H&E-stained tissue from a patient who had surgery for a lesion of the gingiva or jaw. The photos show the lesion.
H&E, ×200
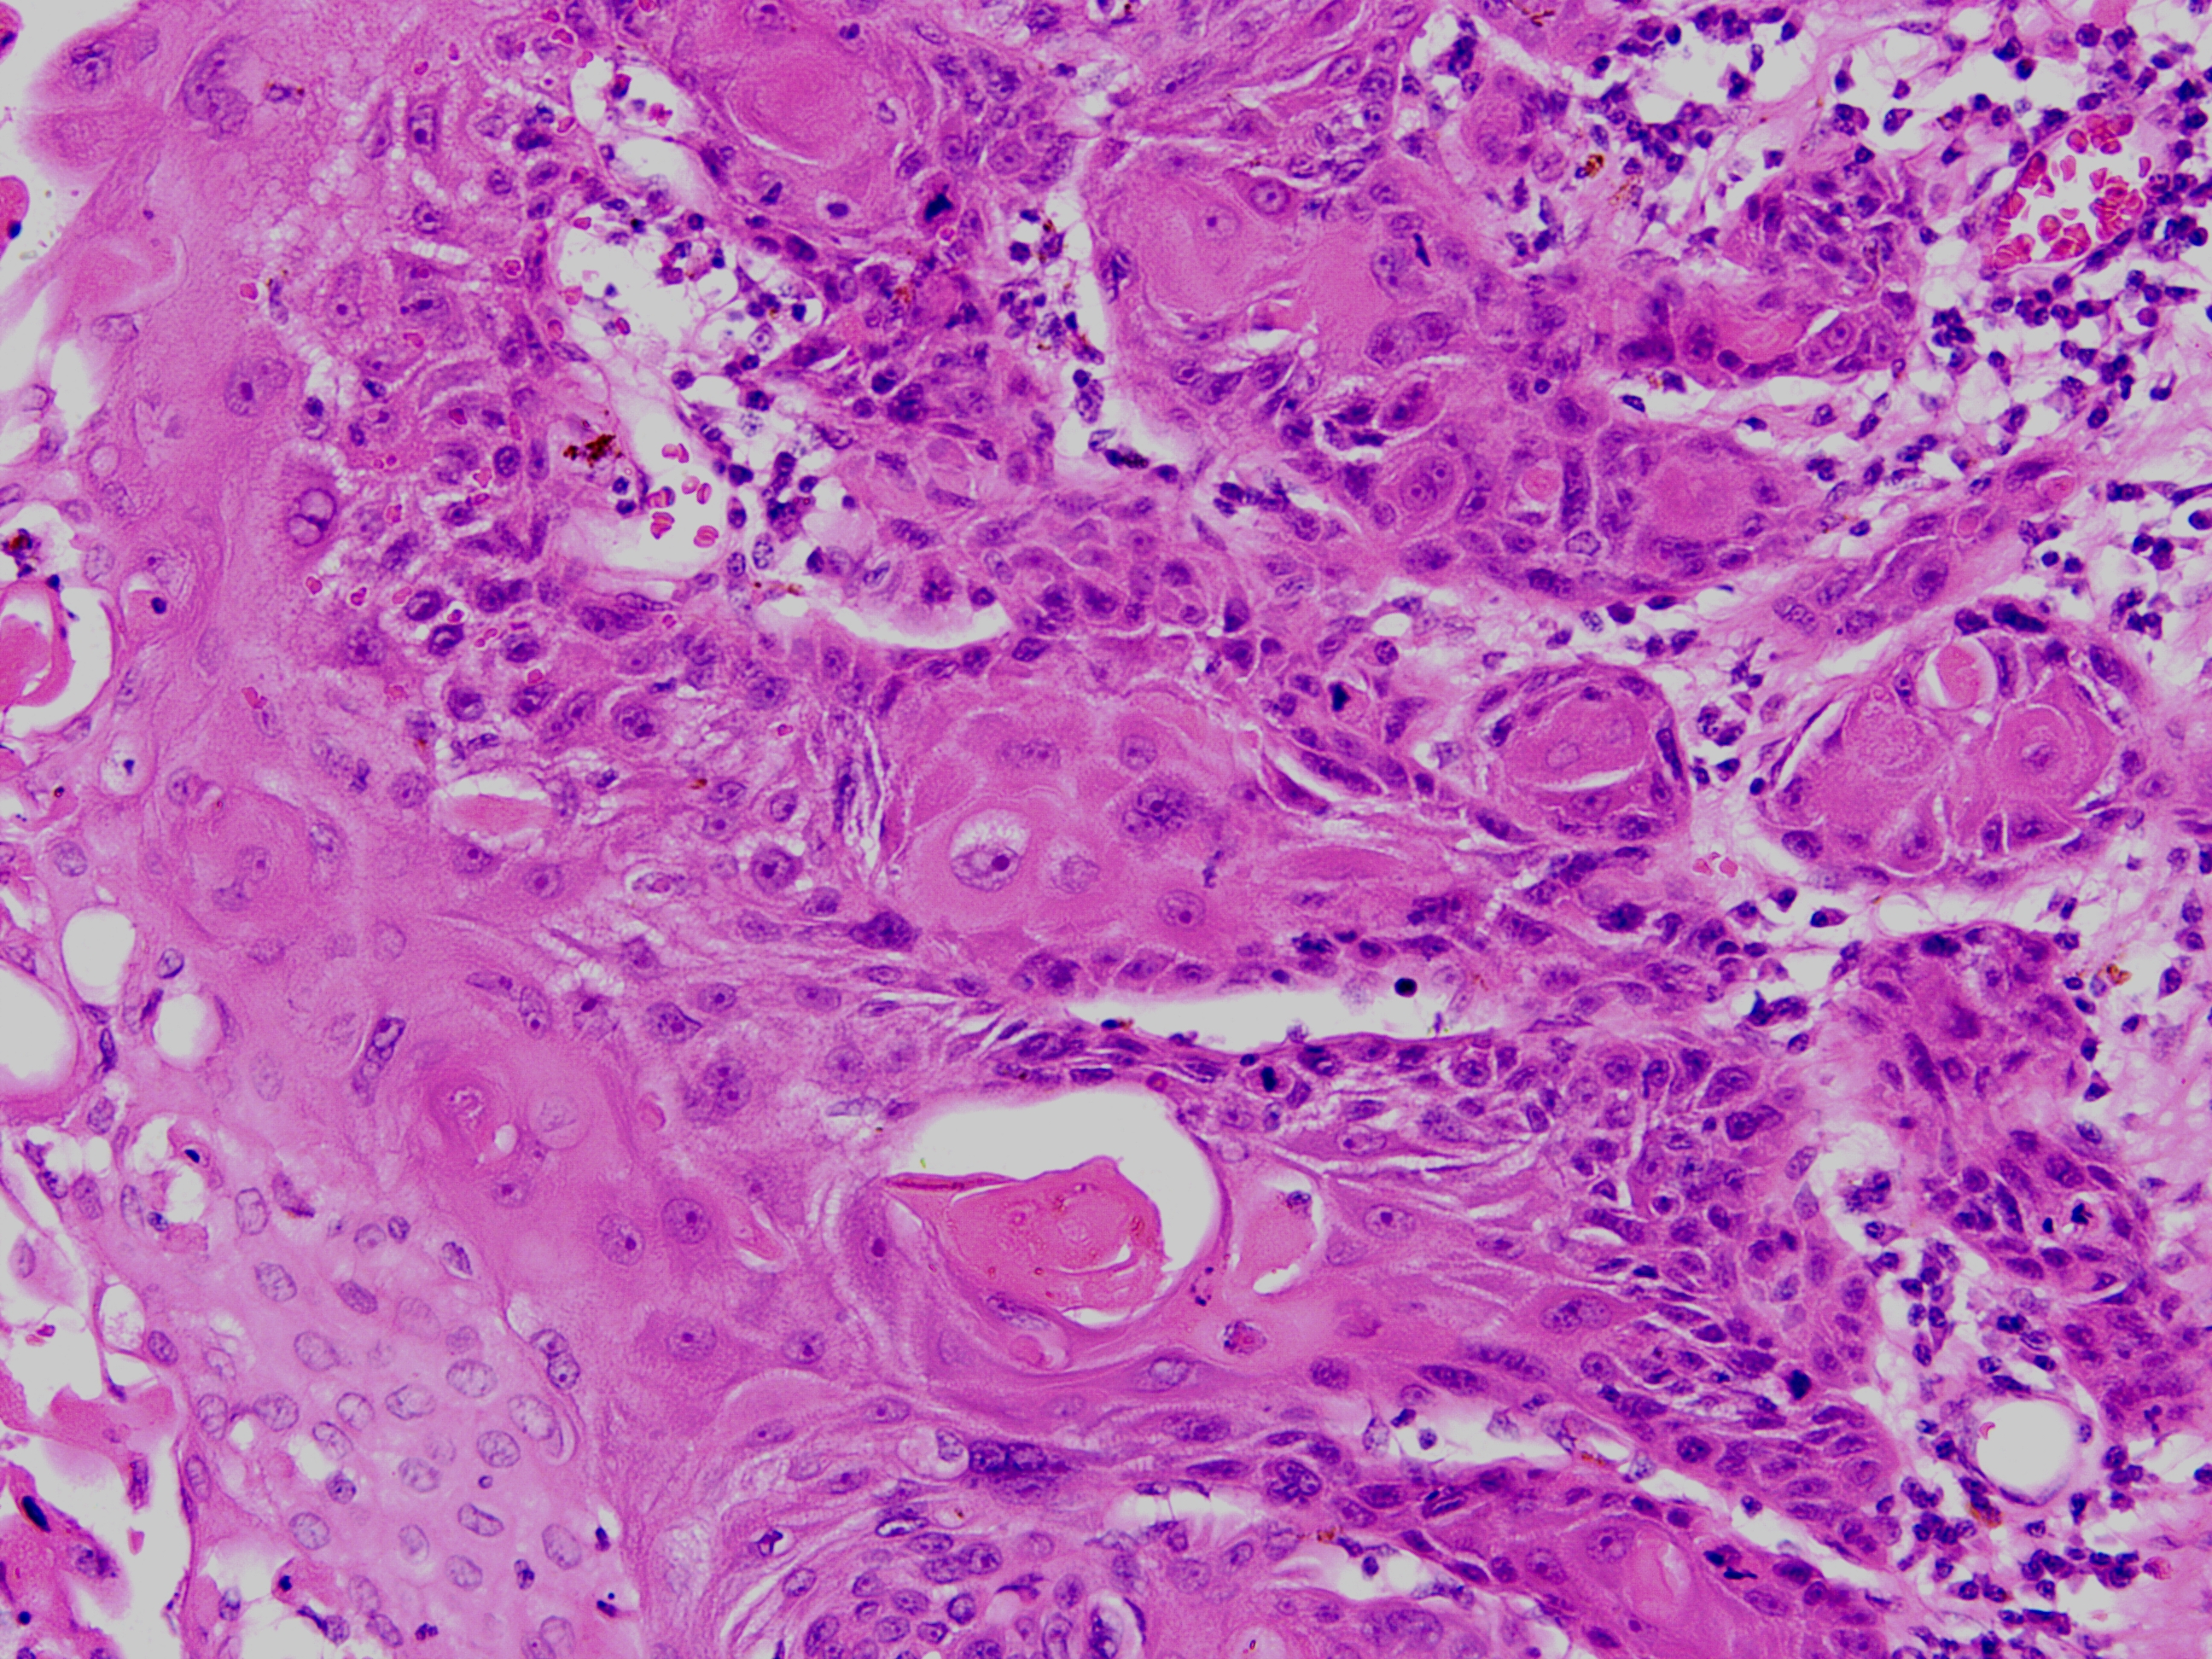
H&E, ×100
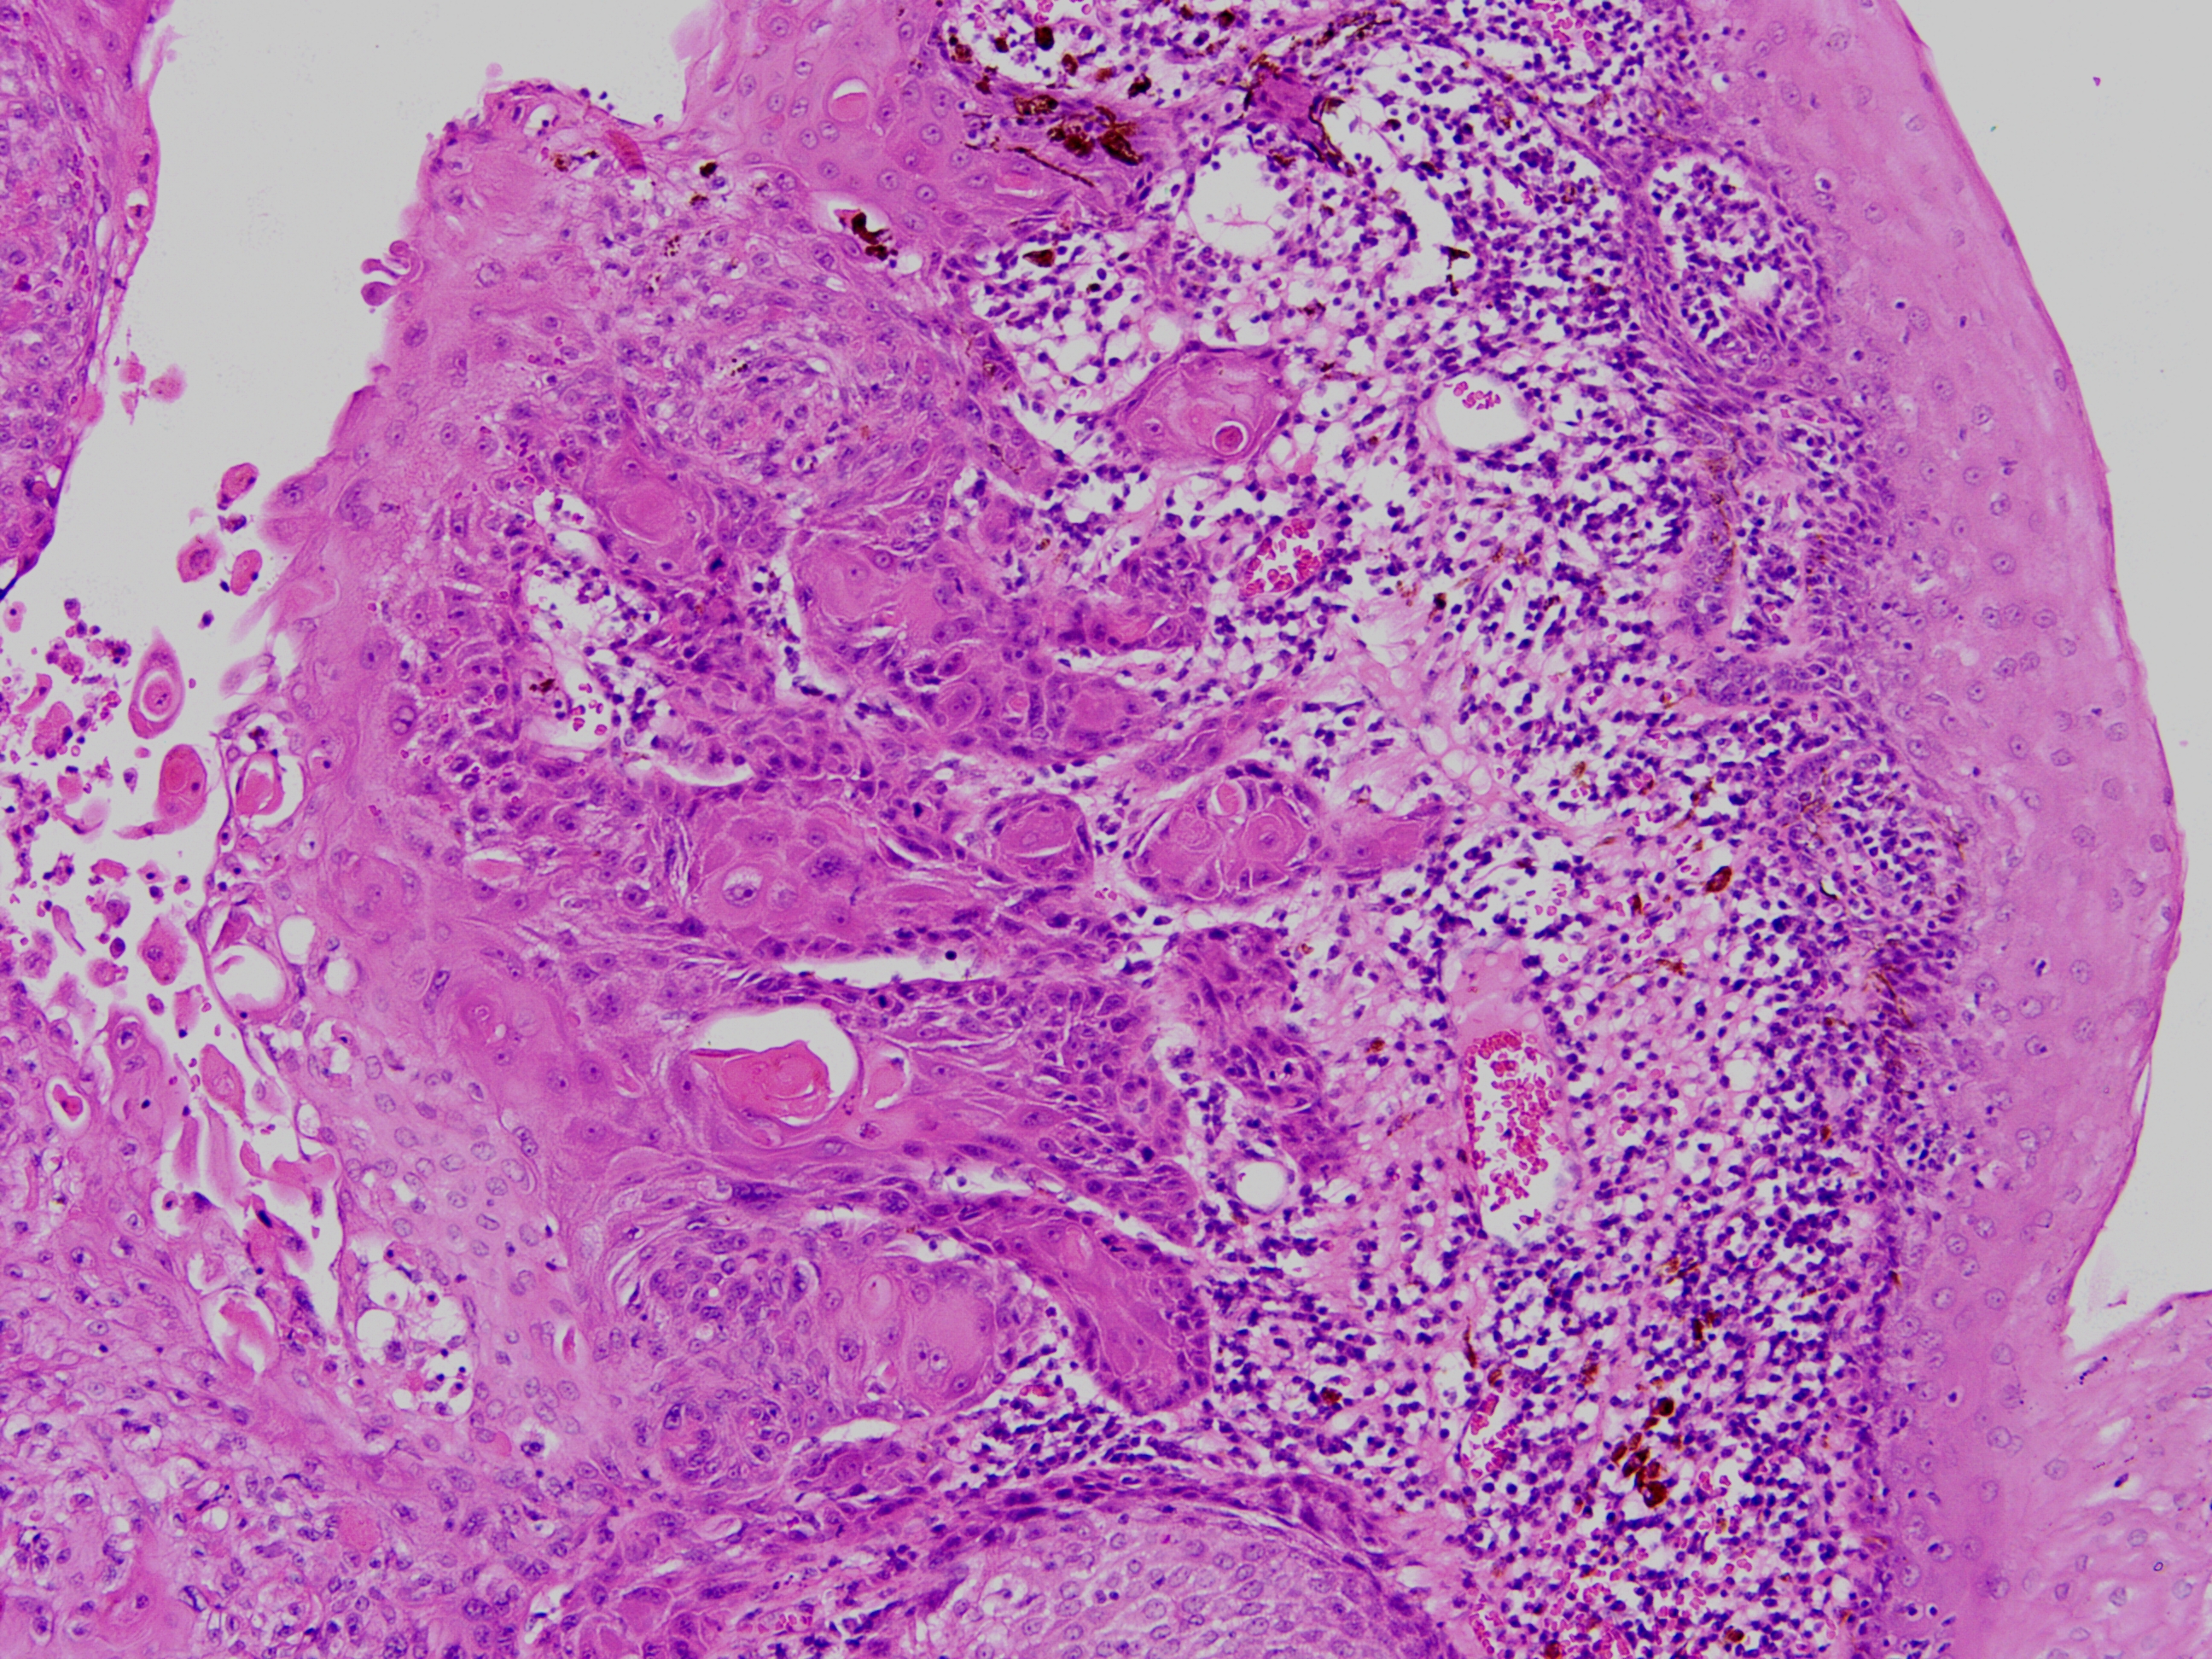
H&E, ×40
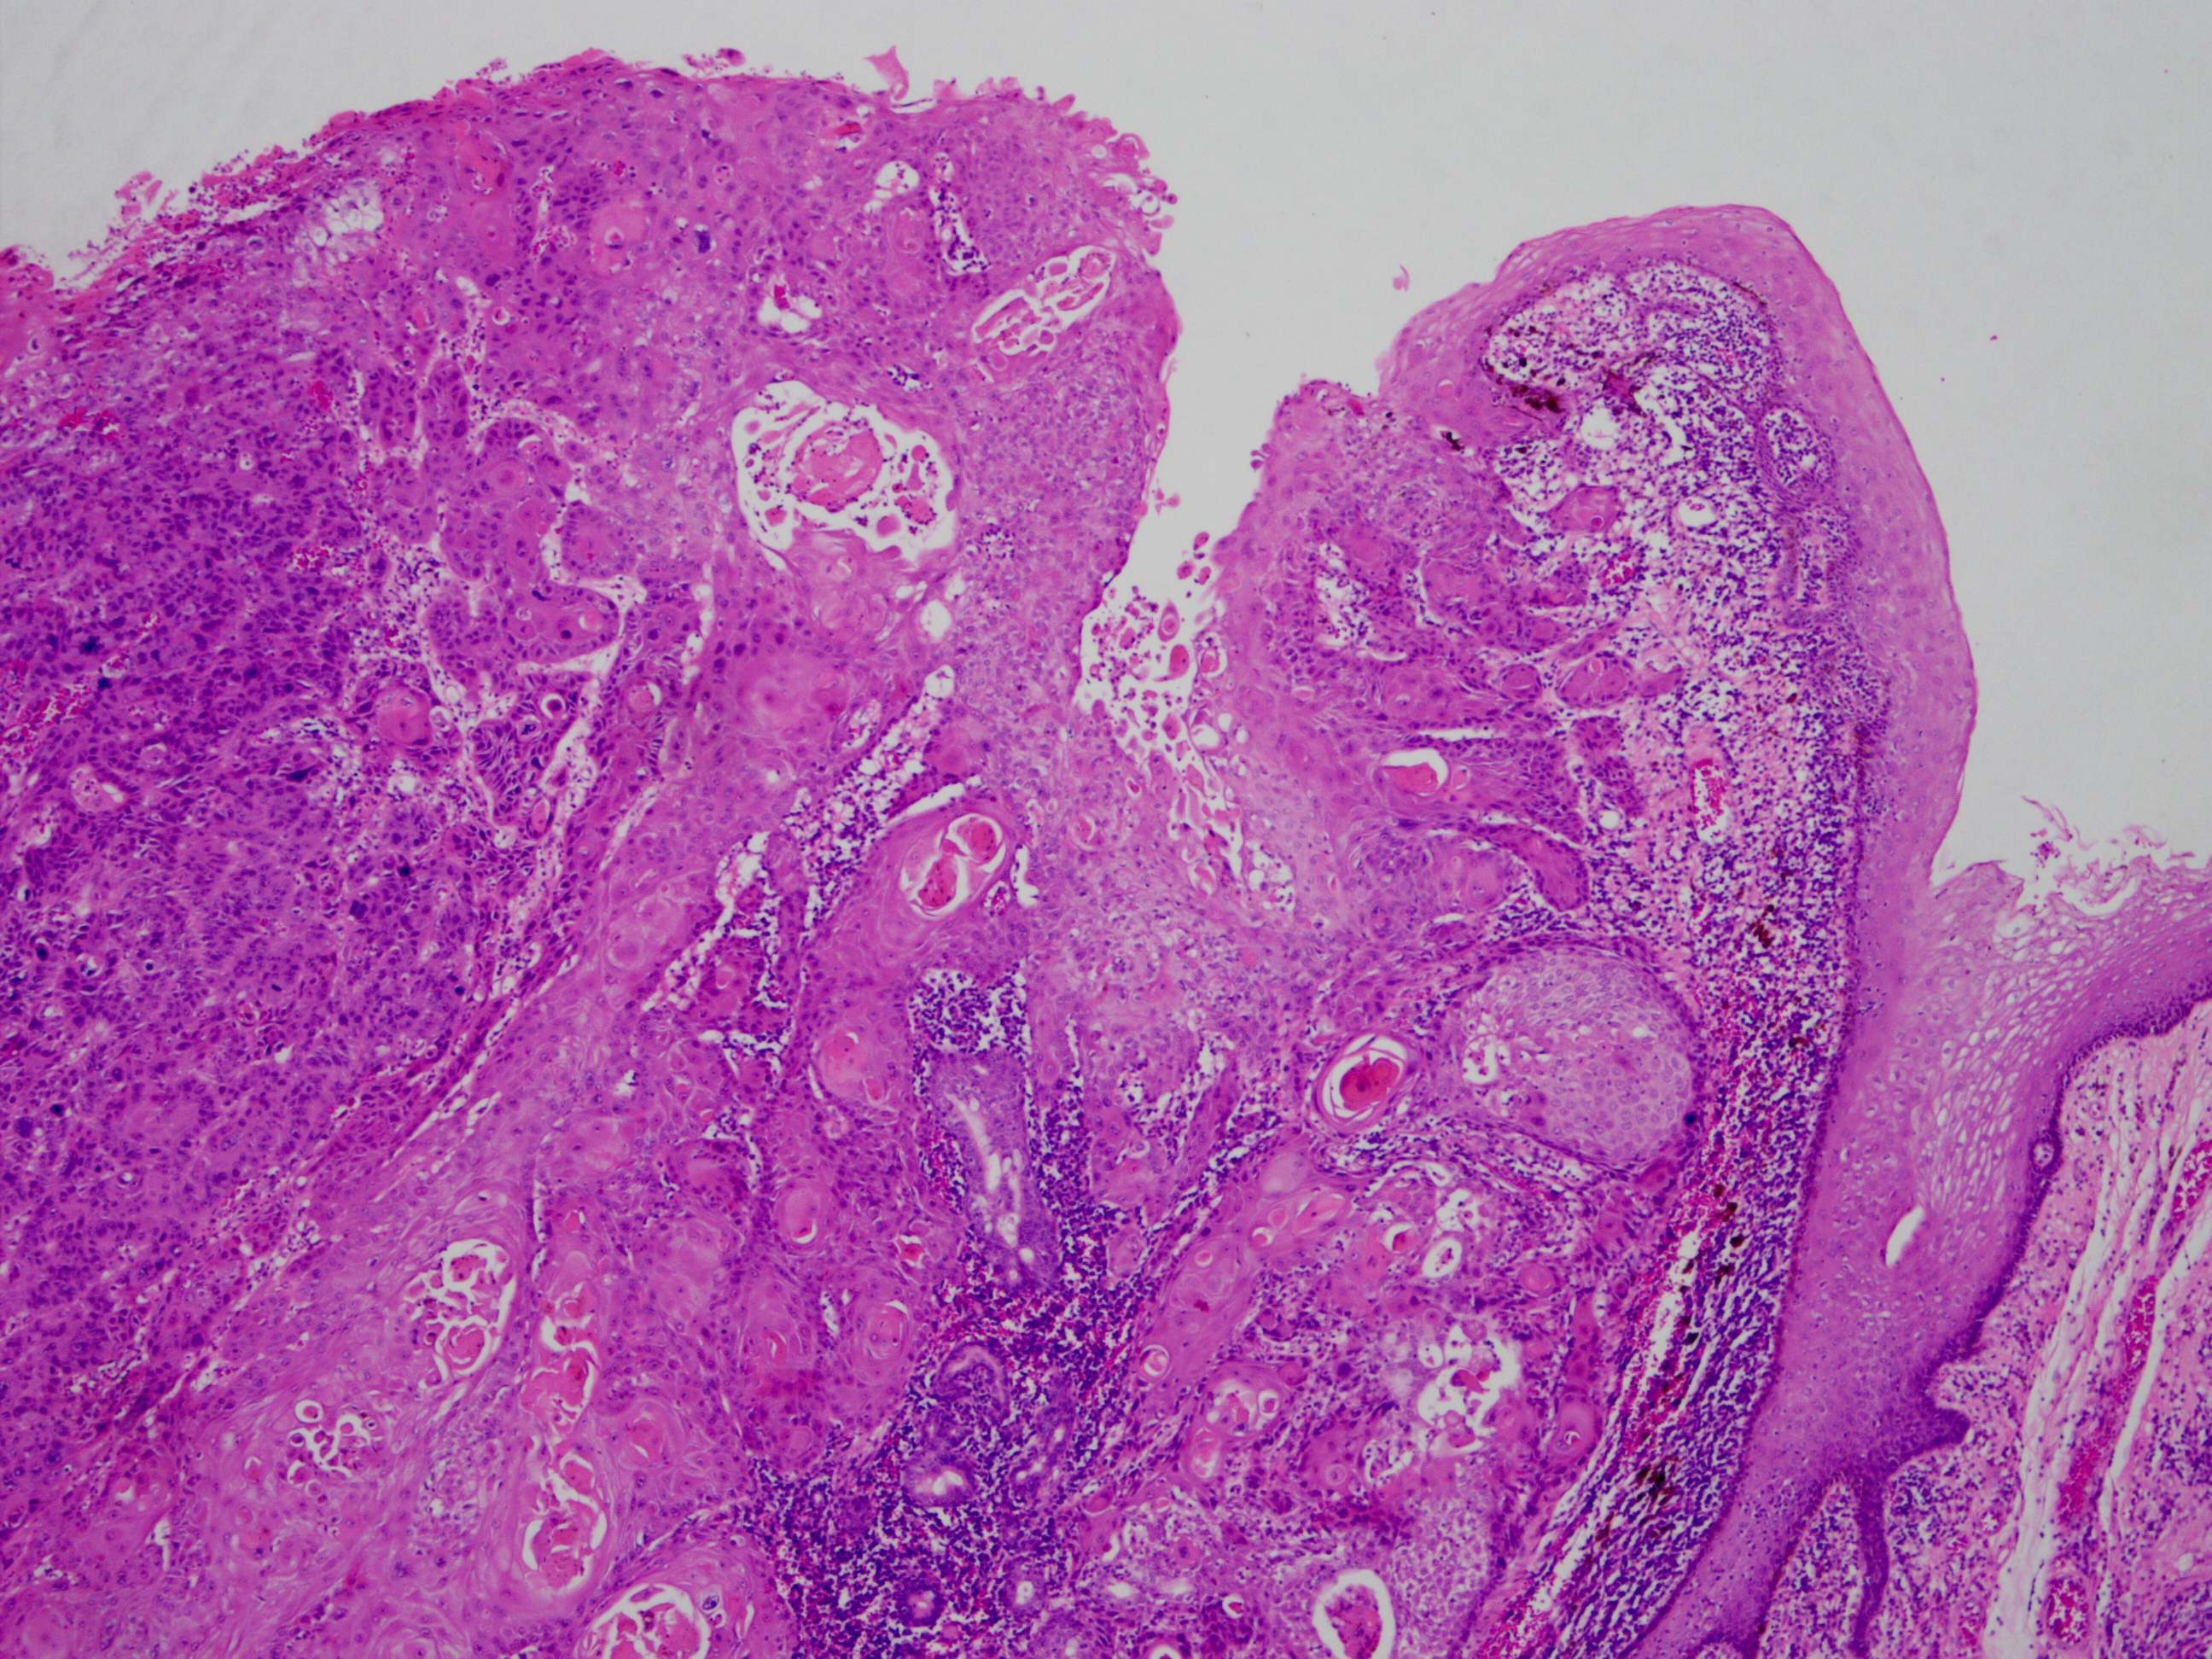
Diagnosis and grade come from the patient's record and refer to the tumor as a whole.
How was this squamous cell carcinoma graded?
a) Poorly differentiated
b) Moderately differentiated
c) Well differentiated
Moderately differentiated (option b).